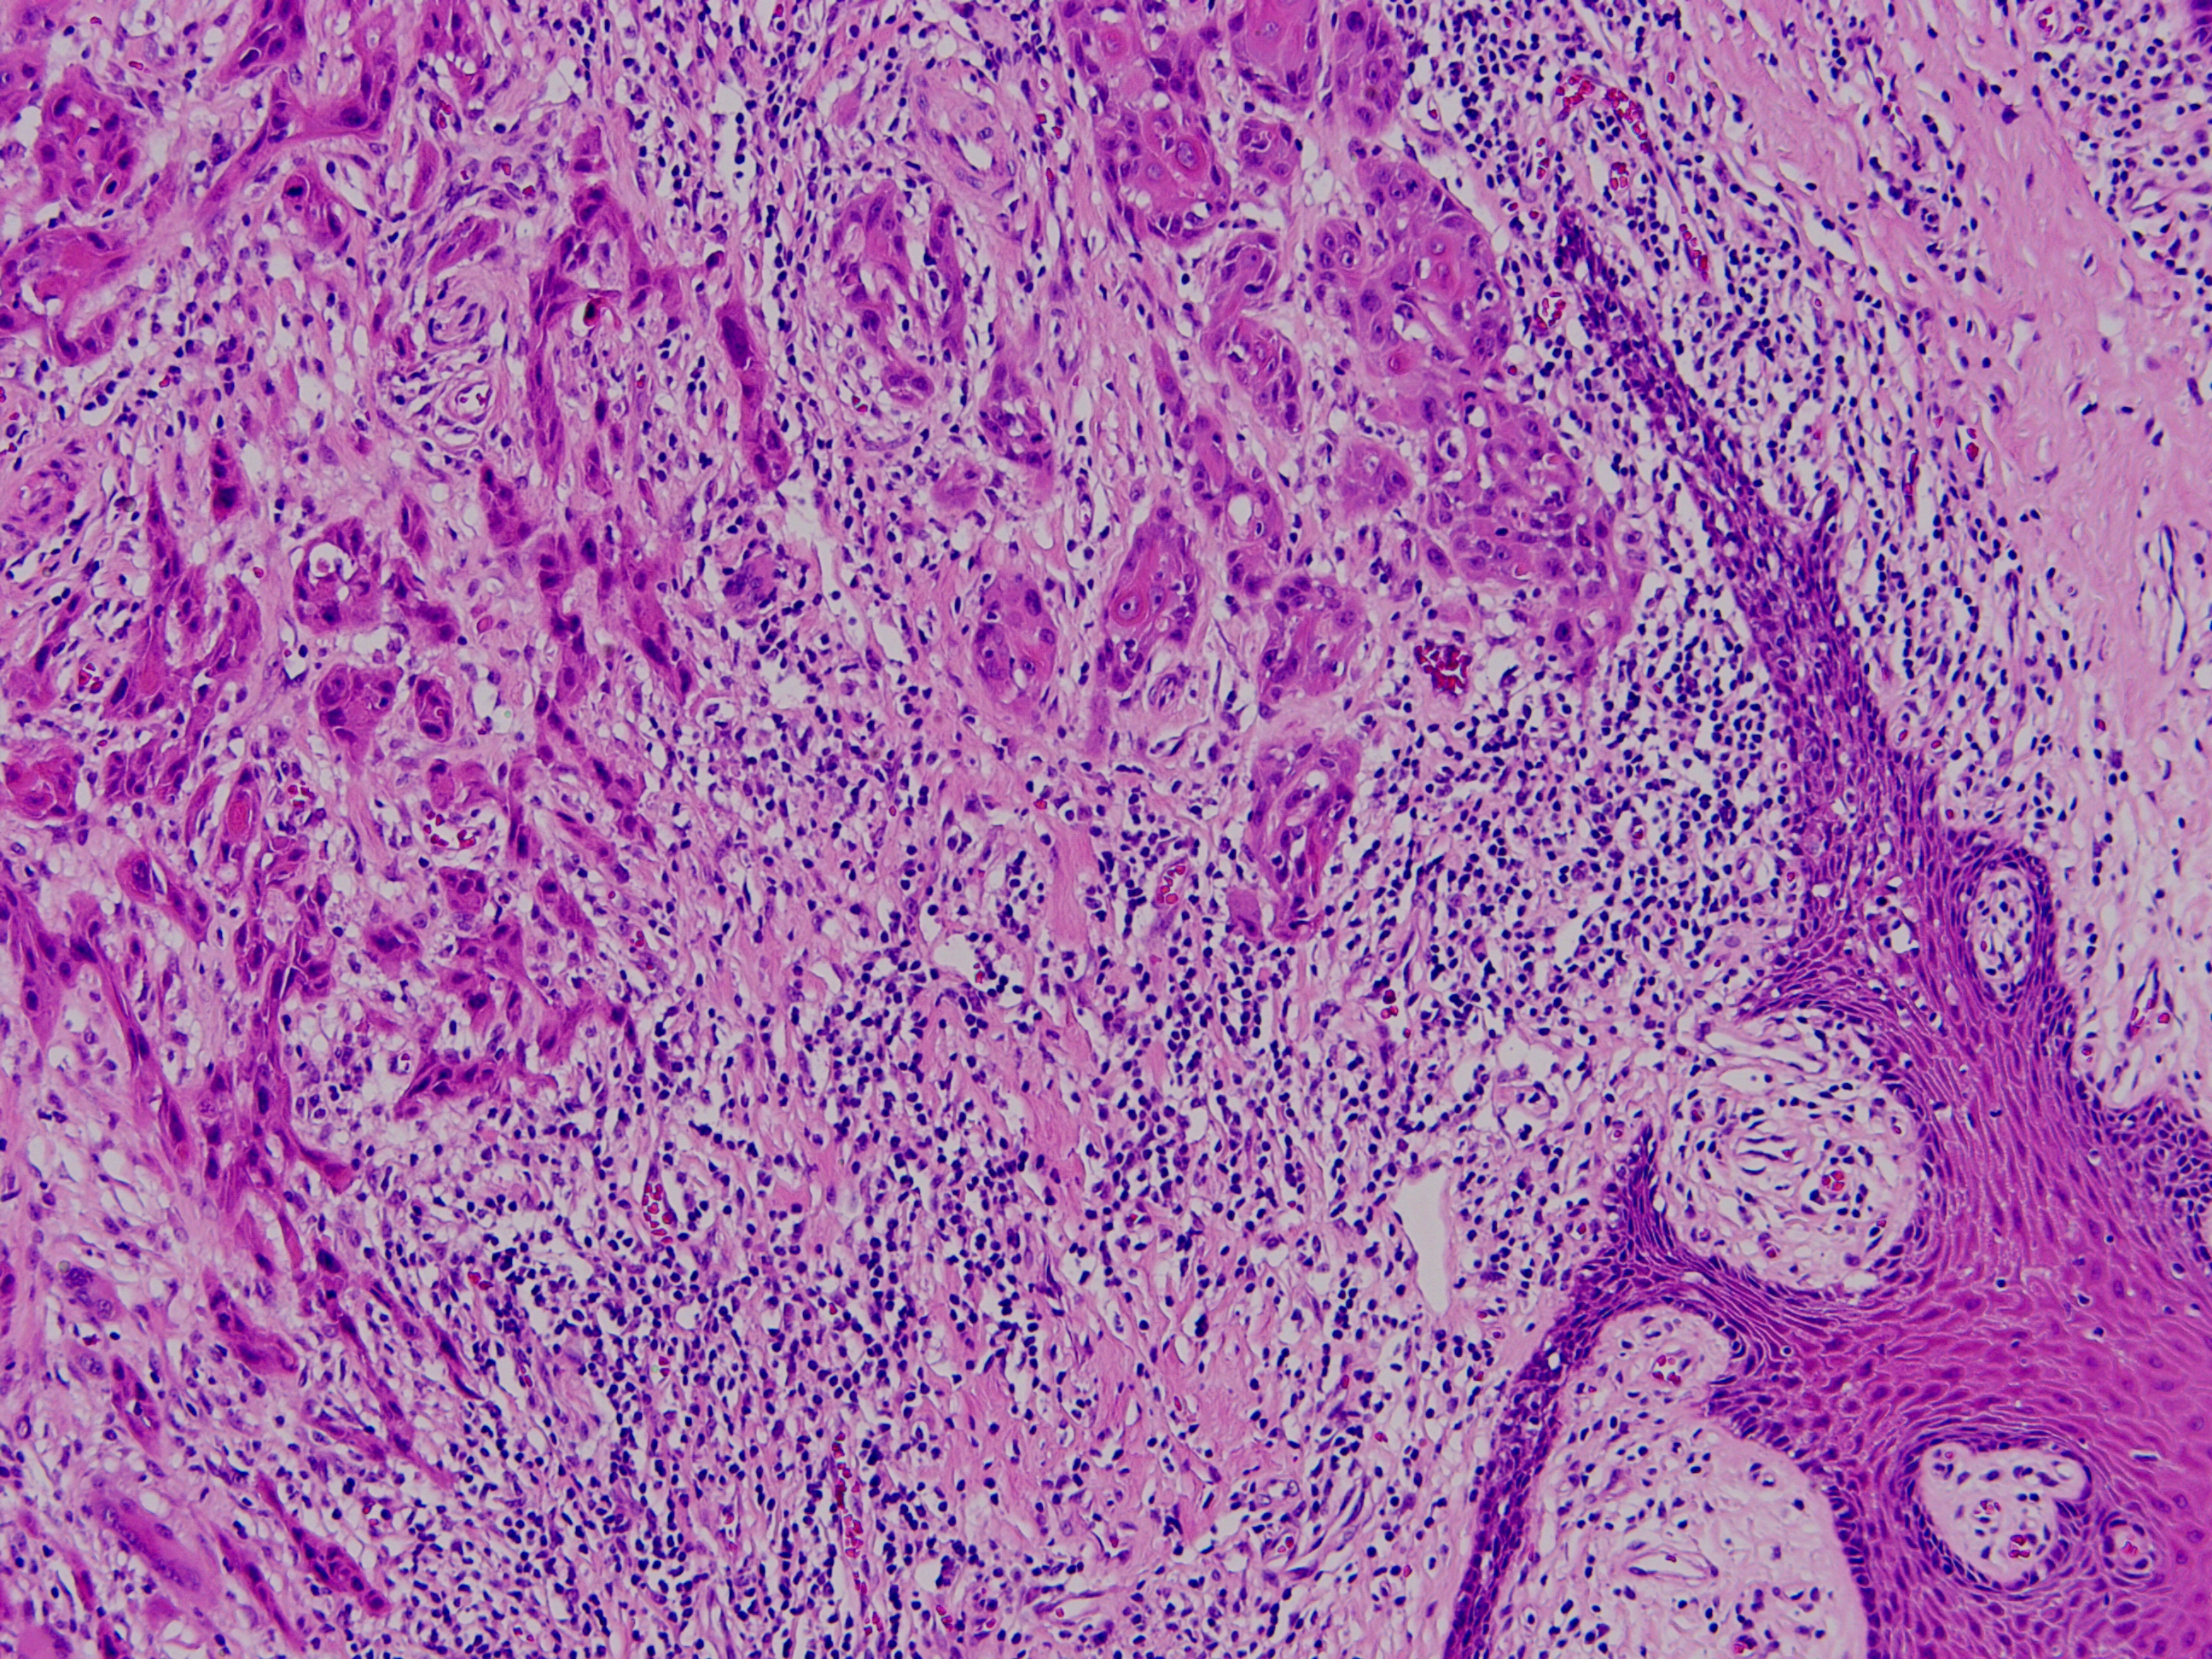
Image 1: H&E stain, 10× objective.
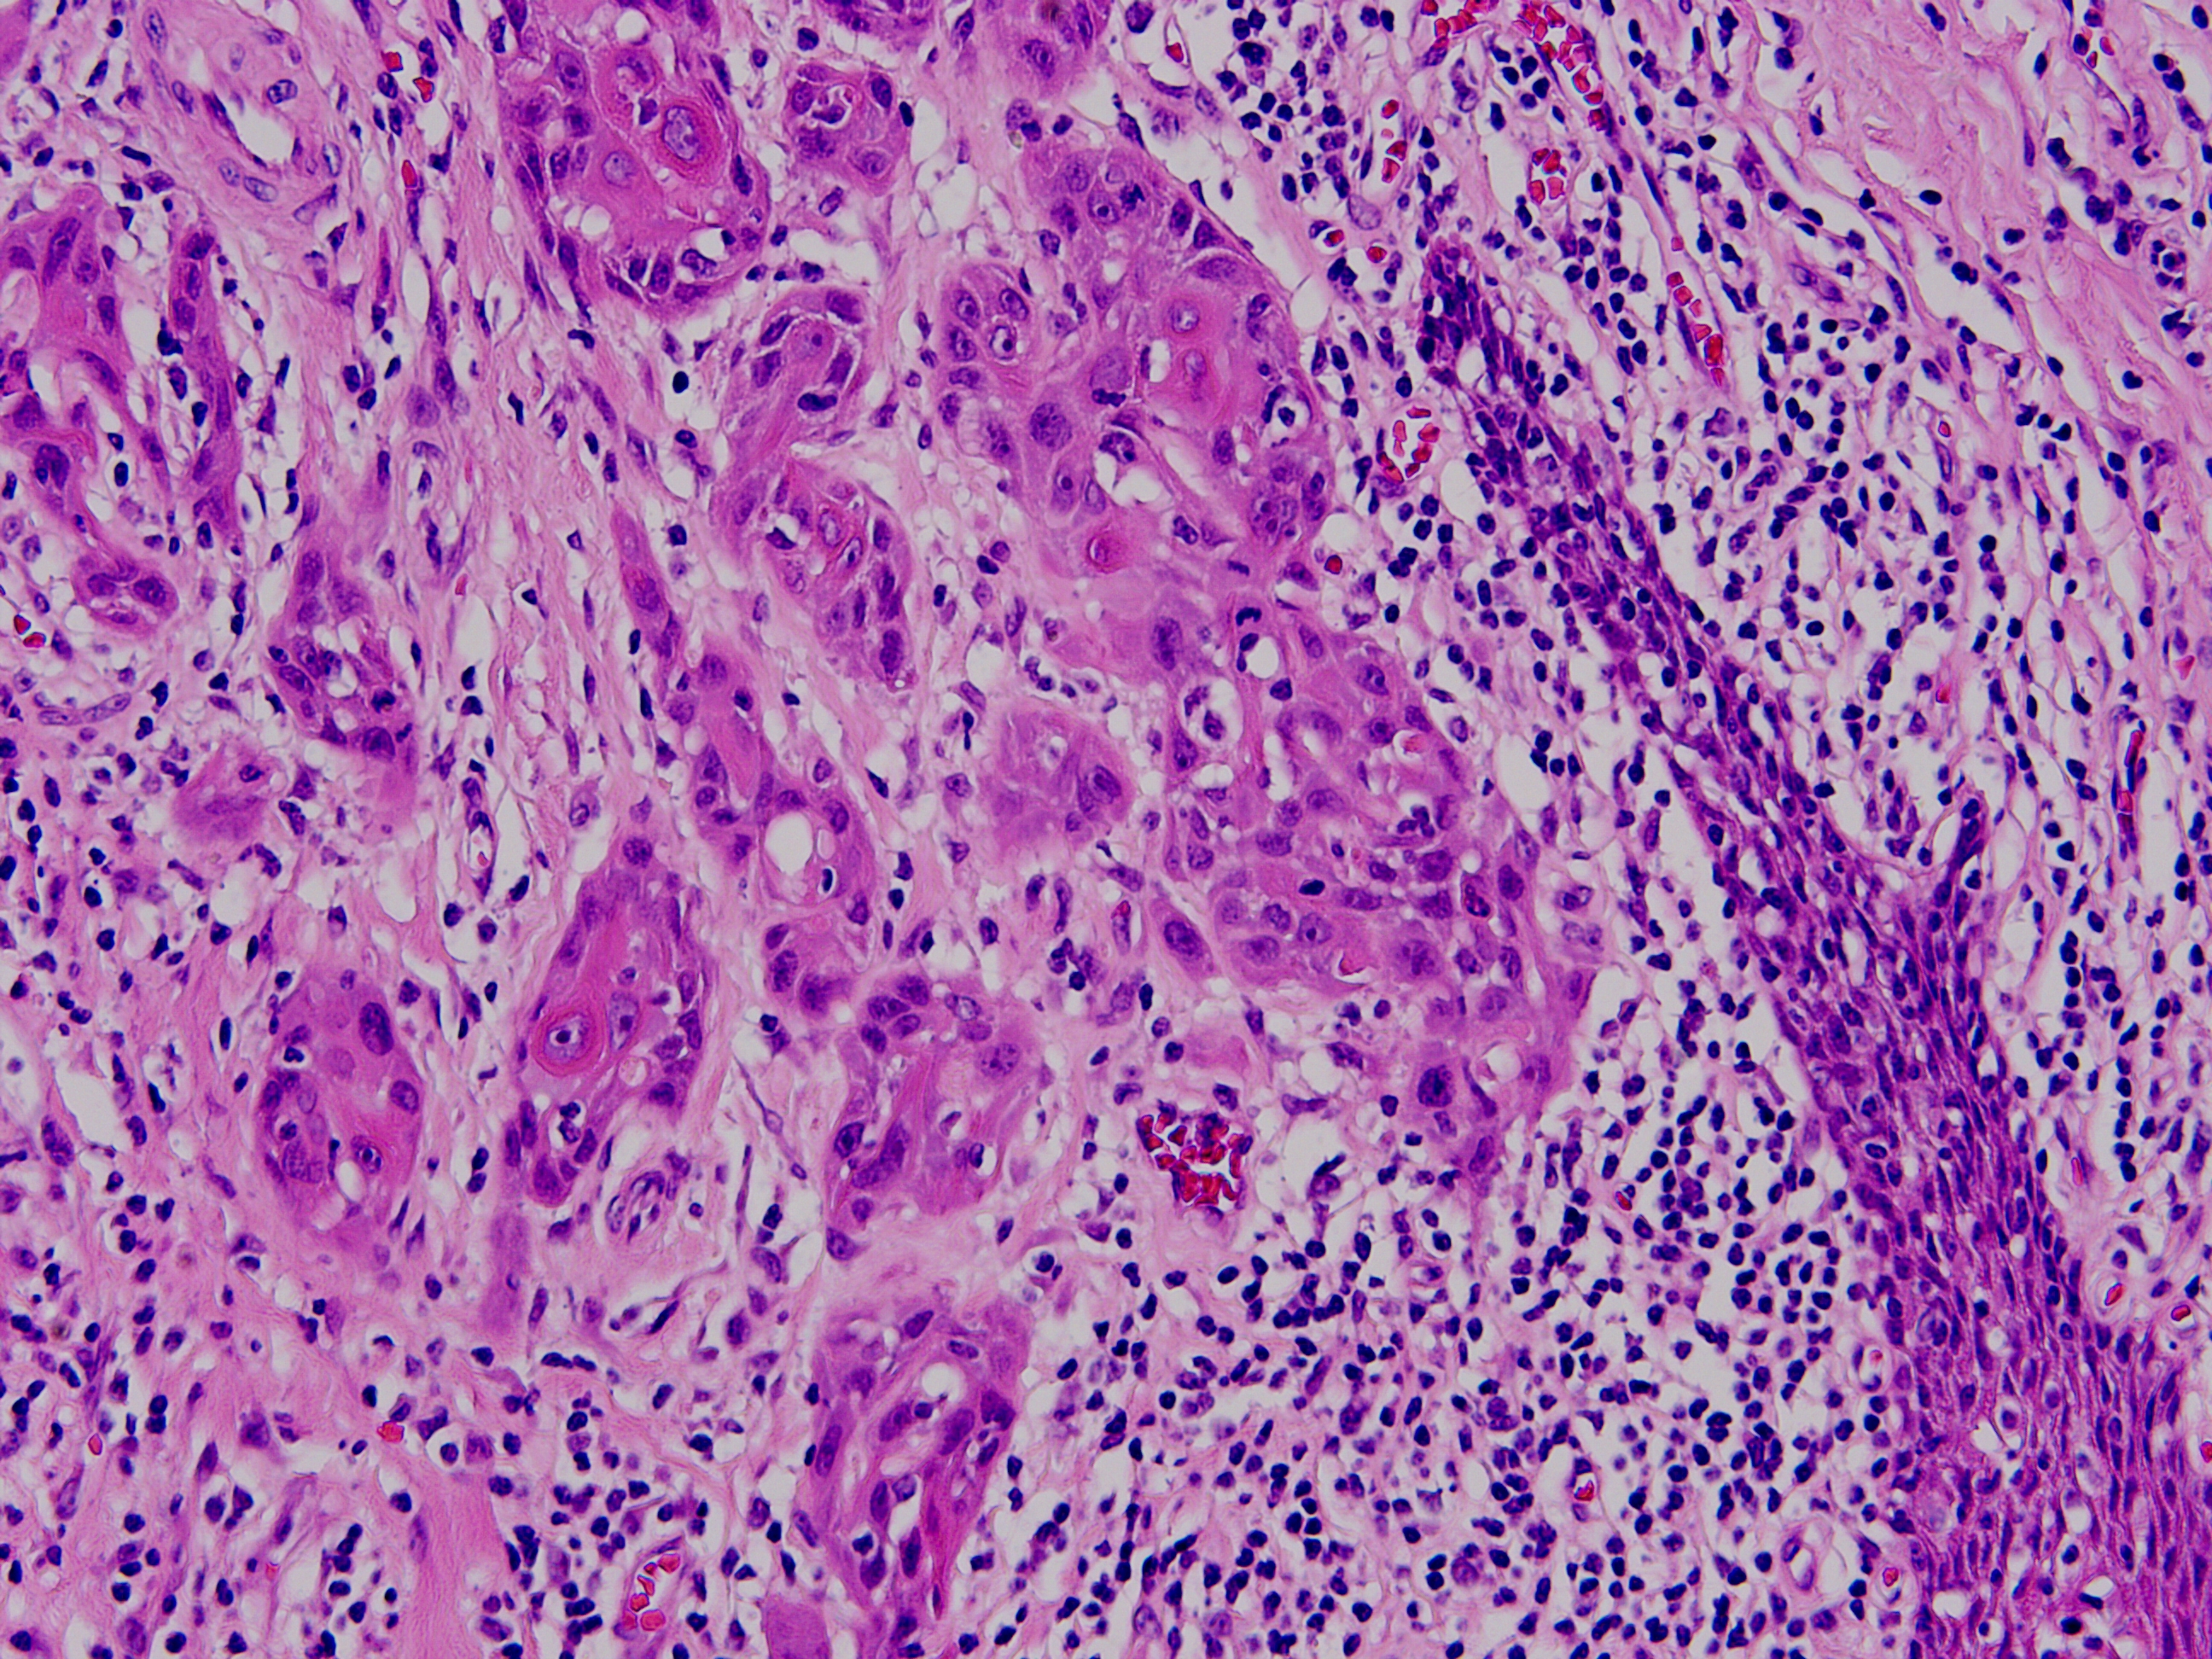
Image 2: H&E stain, 20× objective.
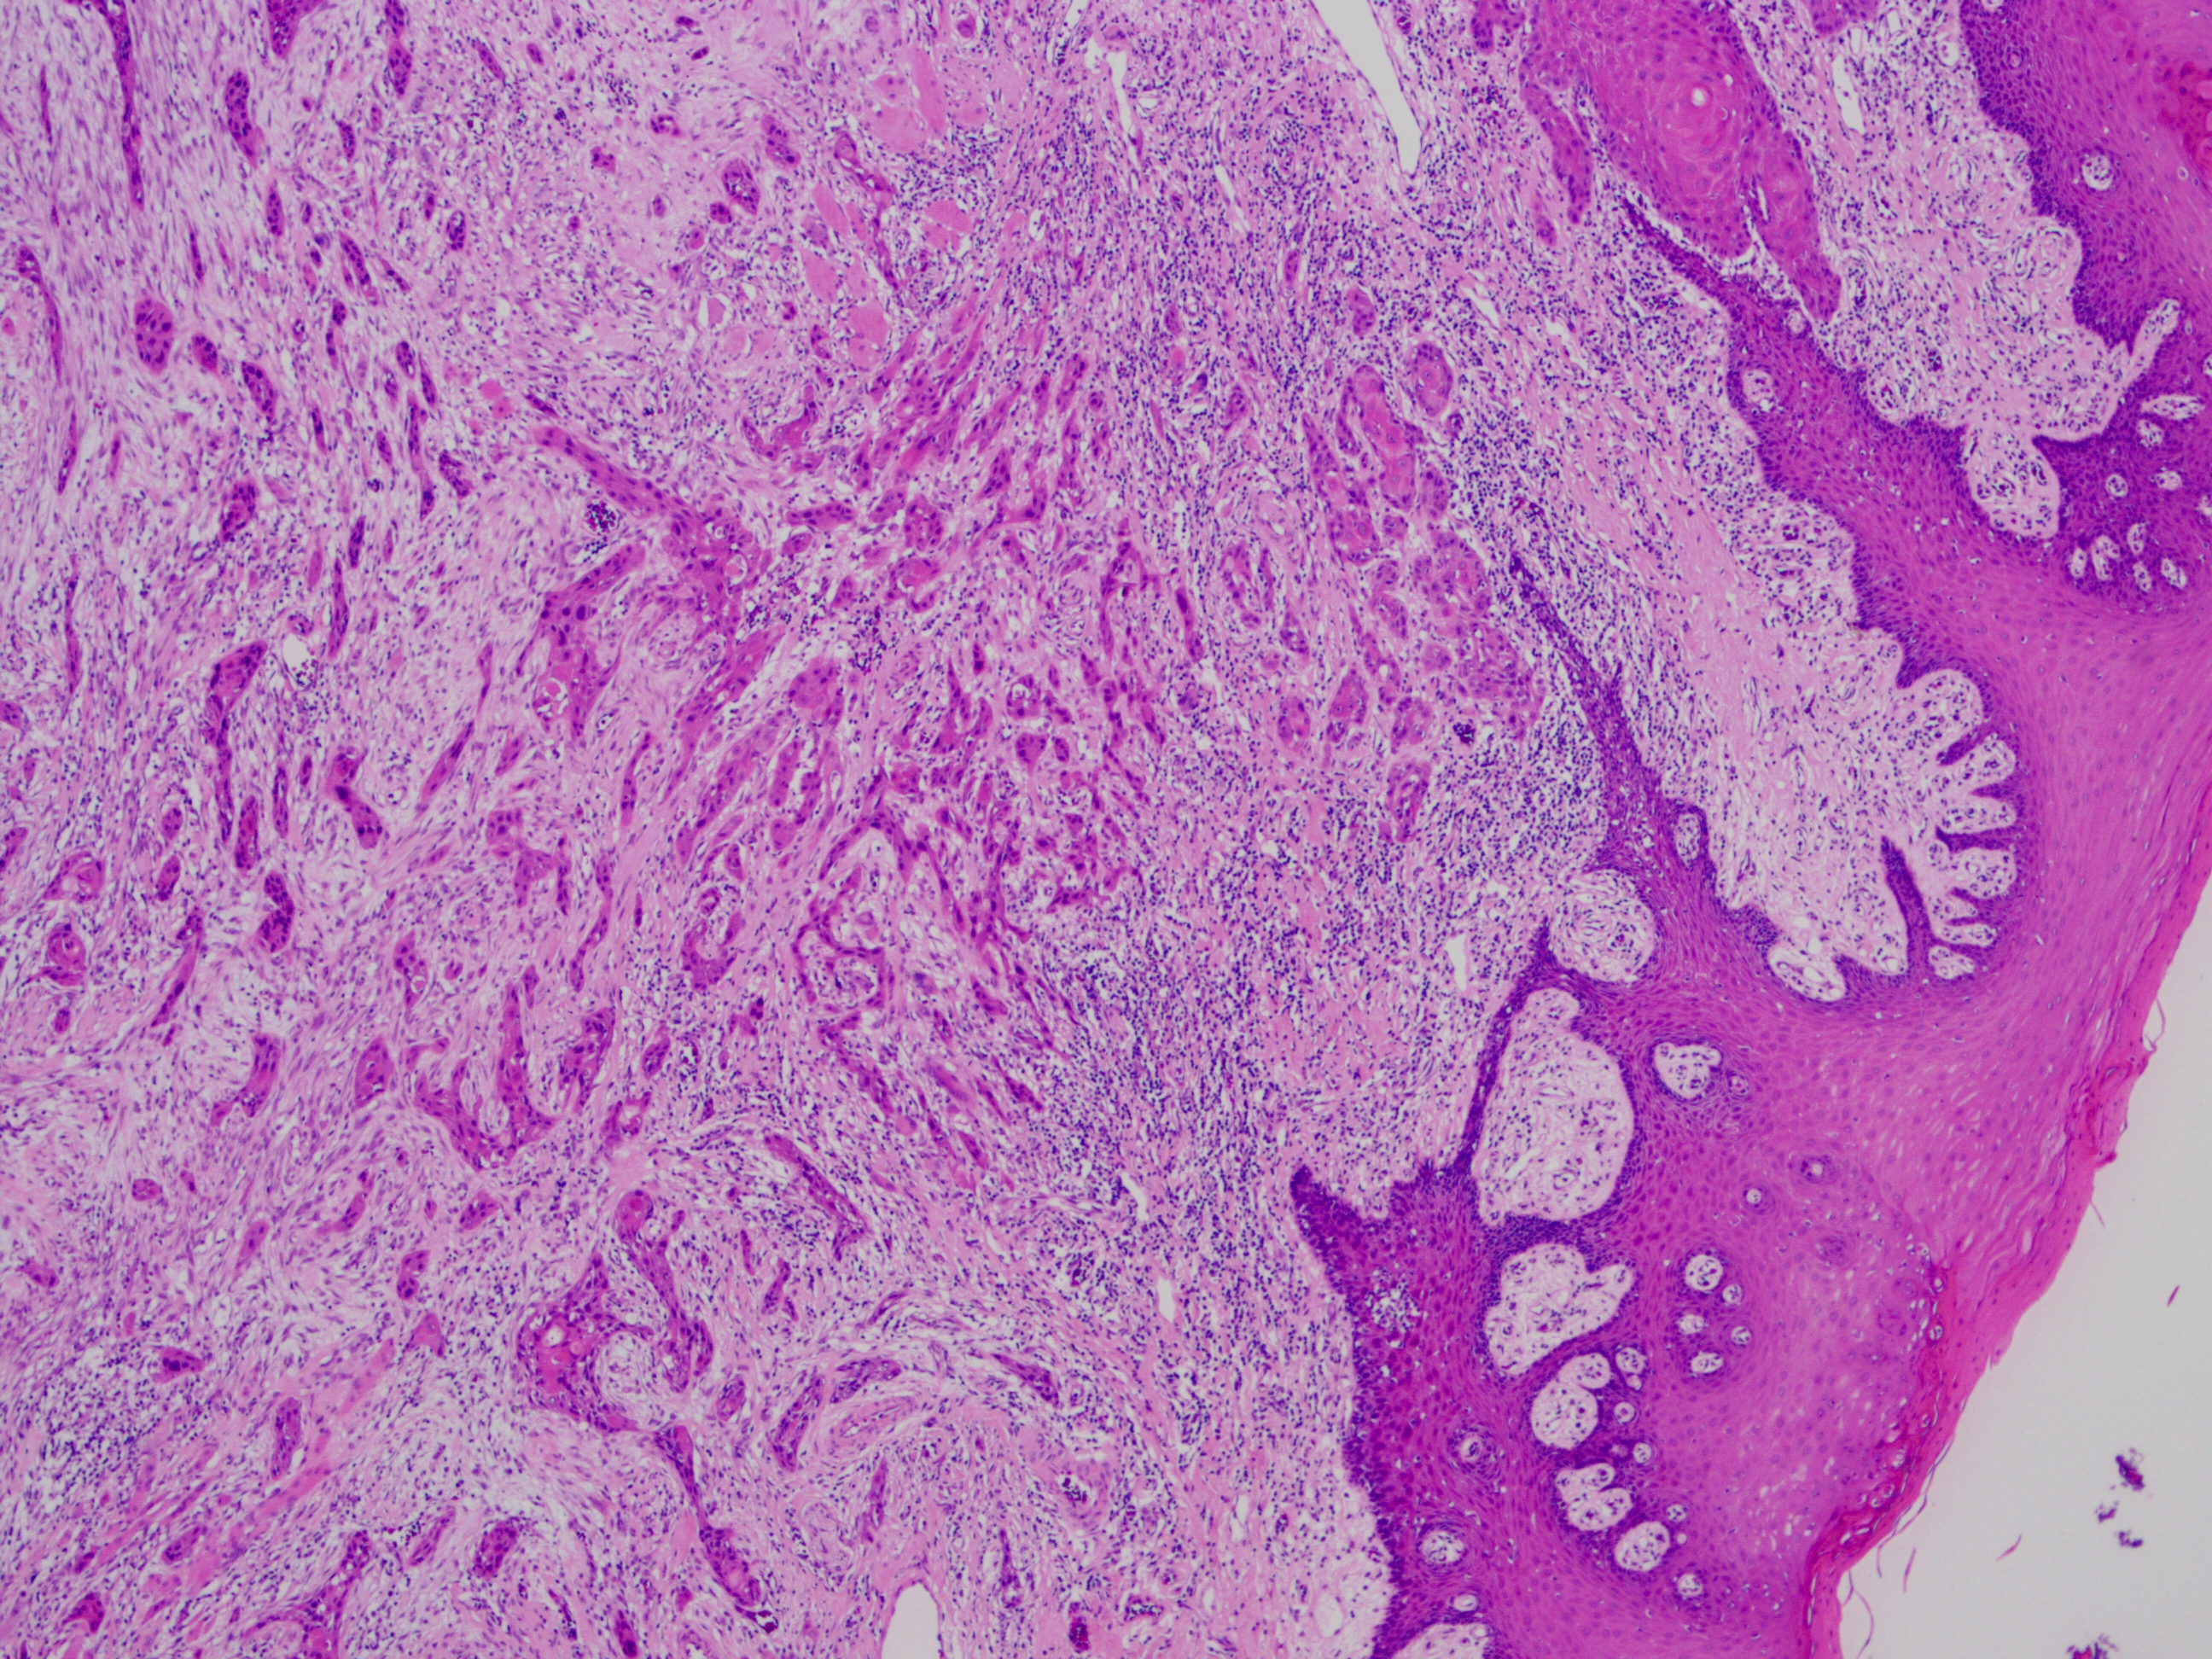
Image 3: H&E stain, 4× objective.
Three views of one area: a lesion removed from the tongue, stained with H&E, showing the lesion.
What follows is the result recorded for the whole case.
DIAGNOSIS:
Oral squamous cell carcinoma, moderately differentiated.